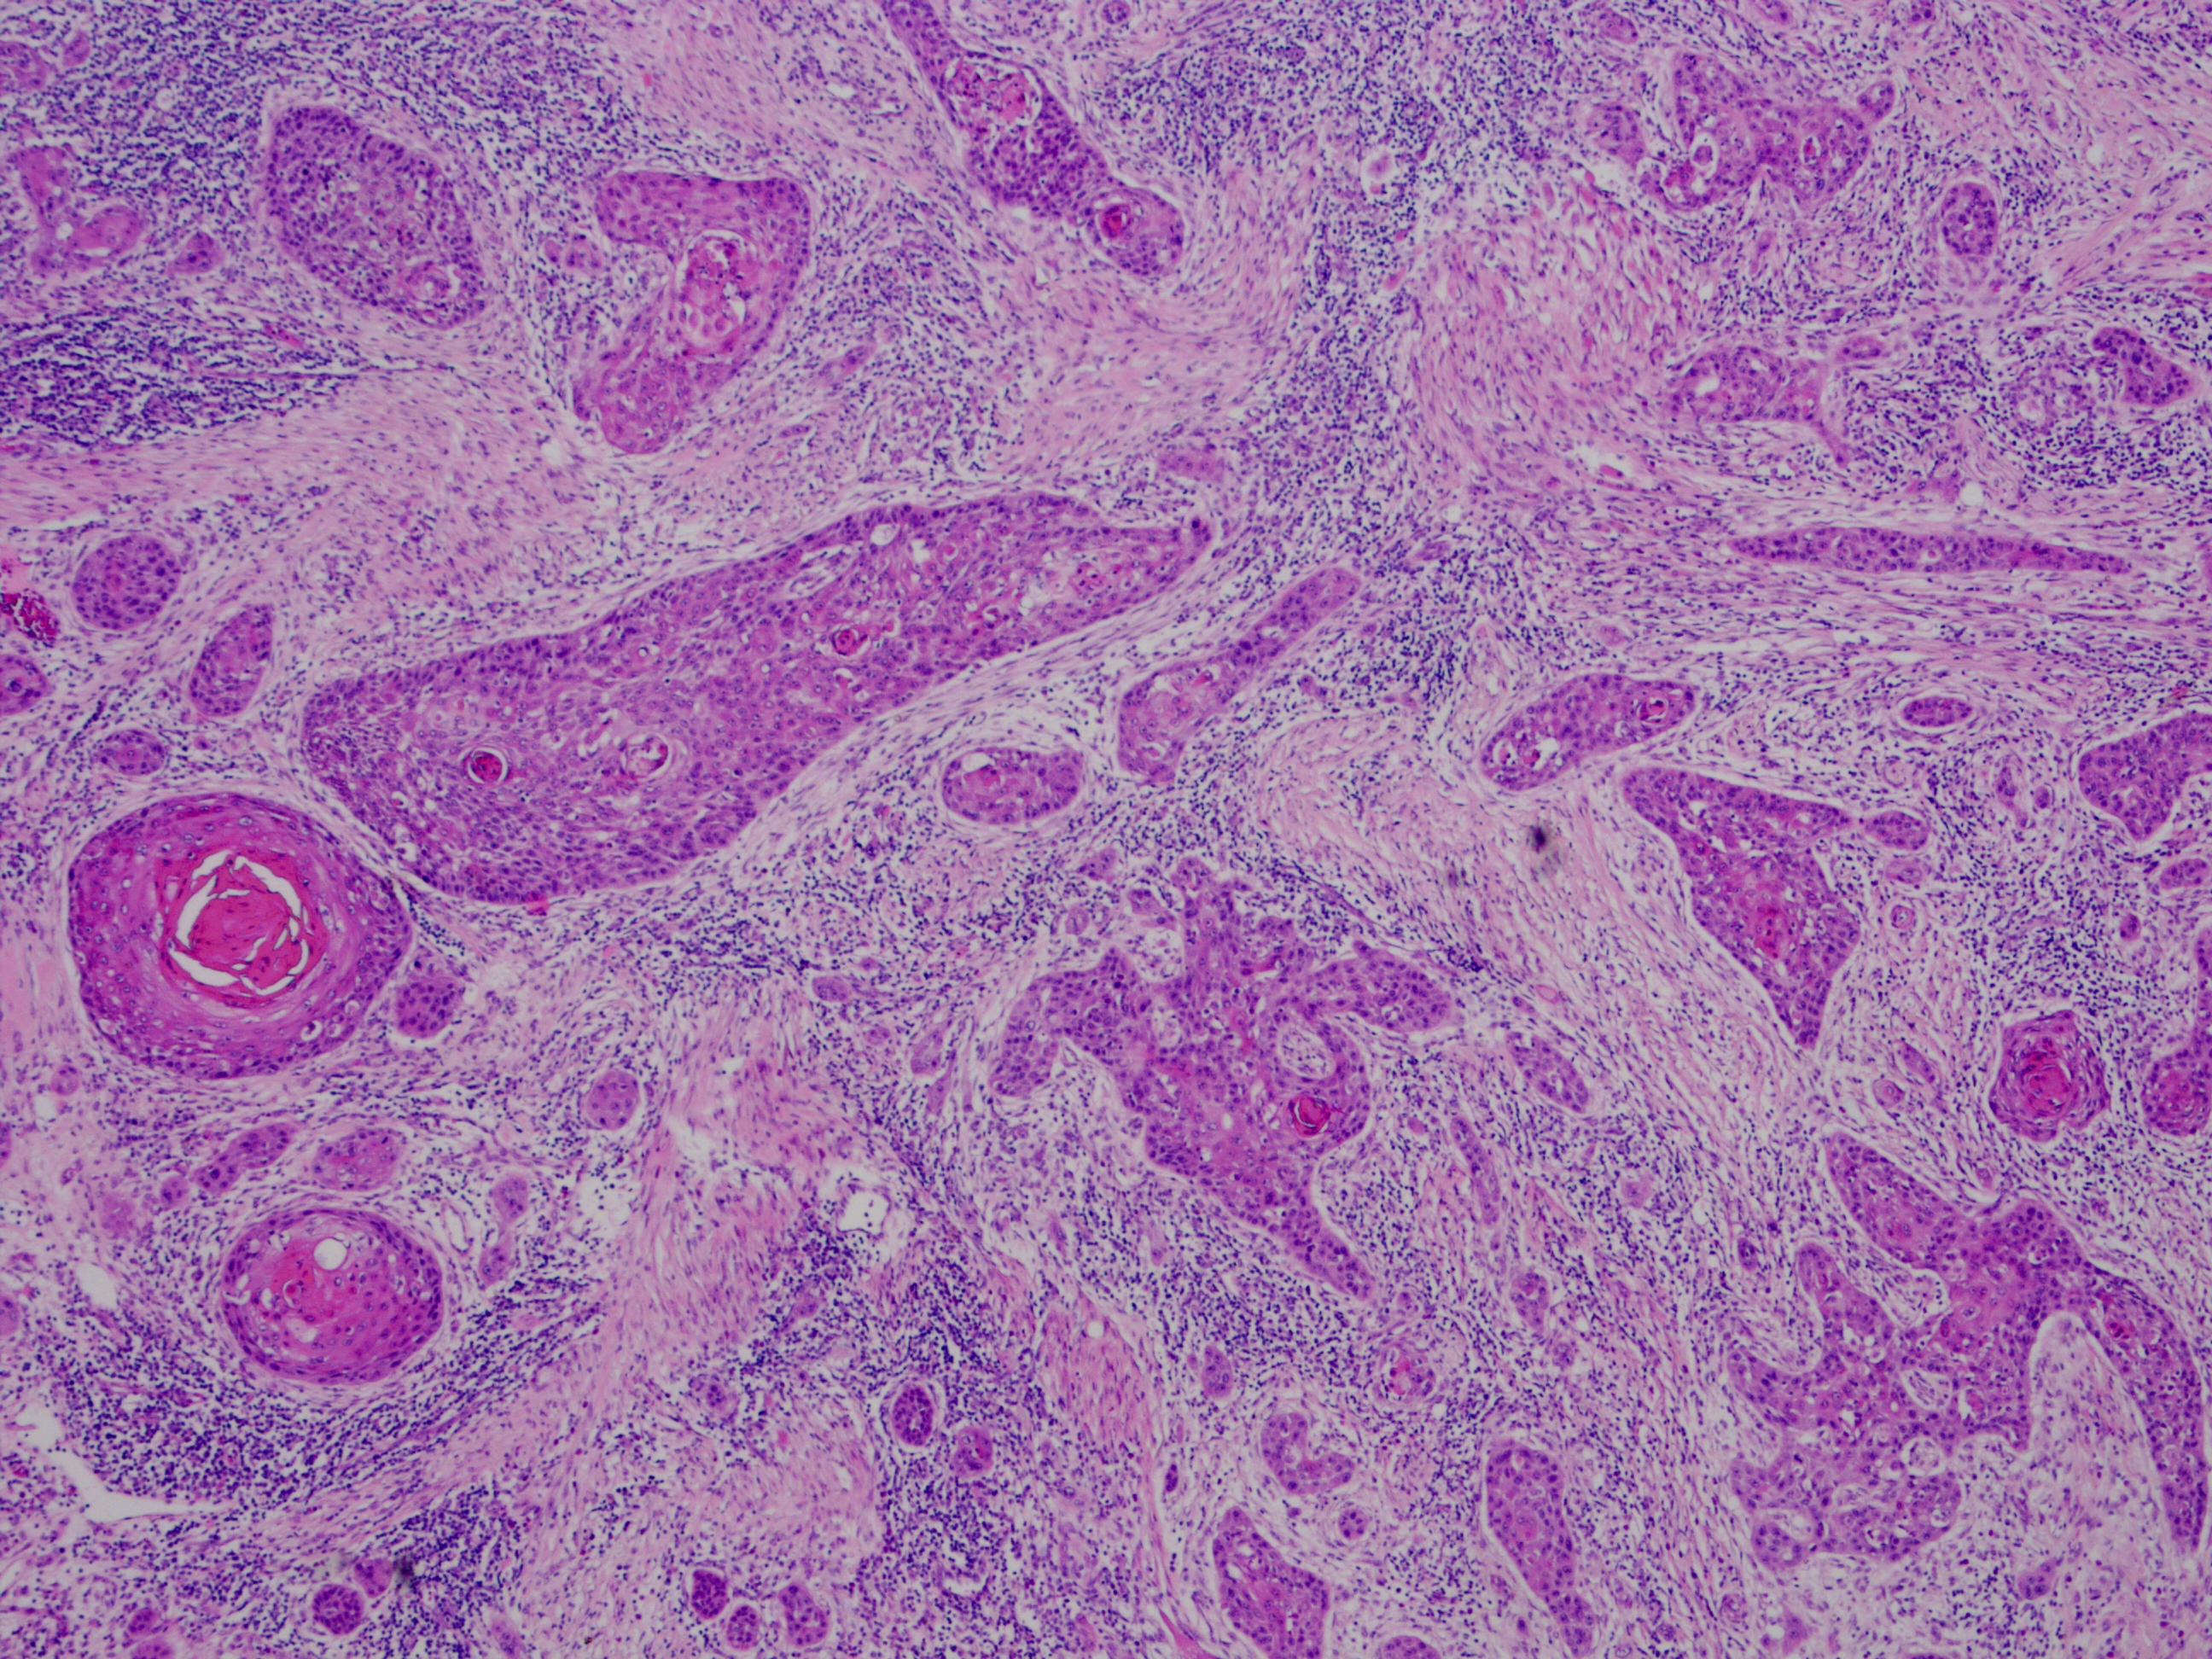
Image 1: H&E stain, total magnification 40×.
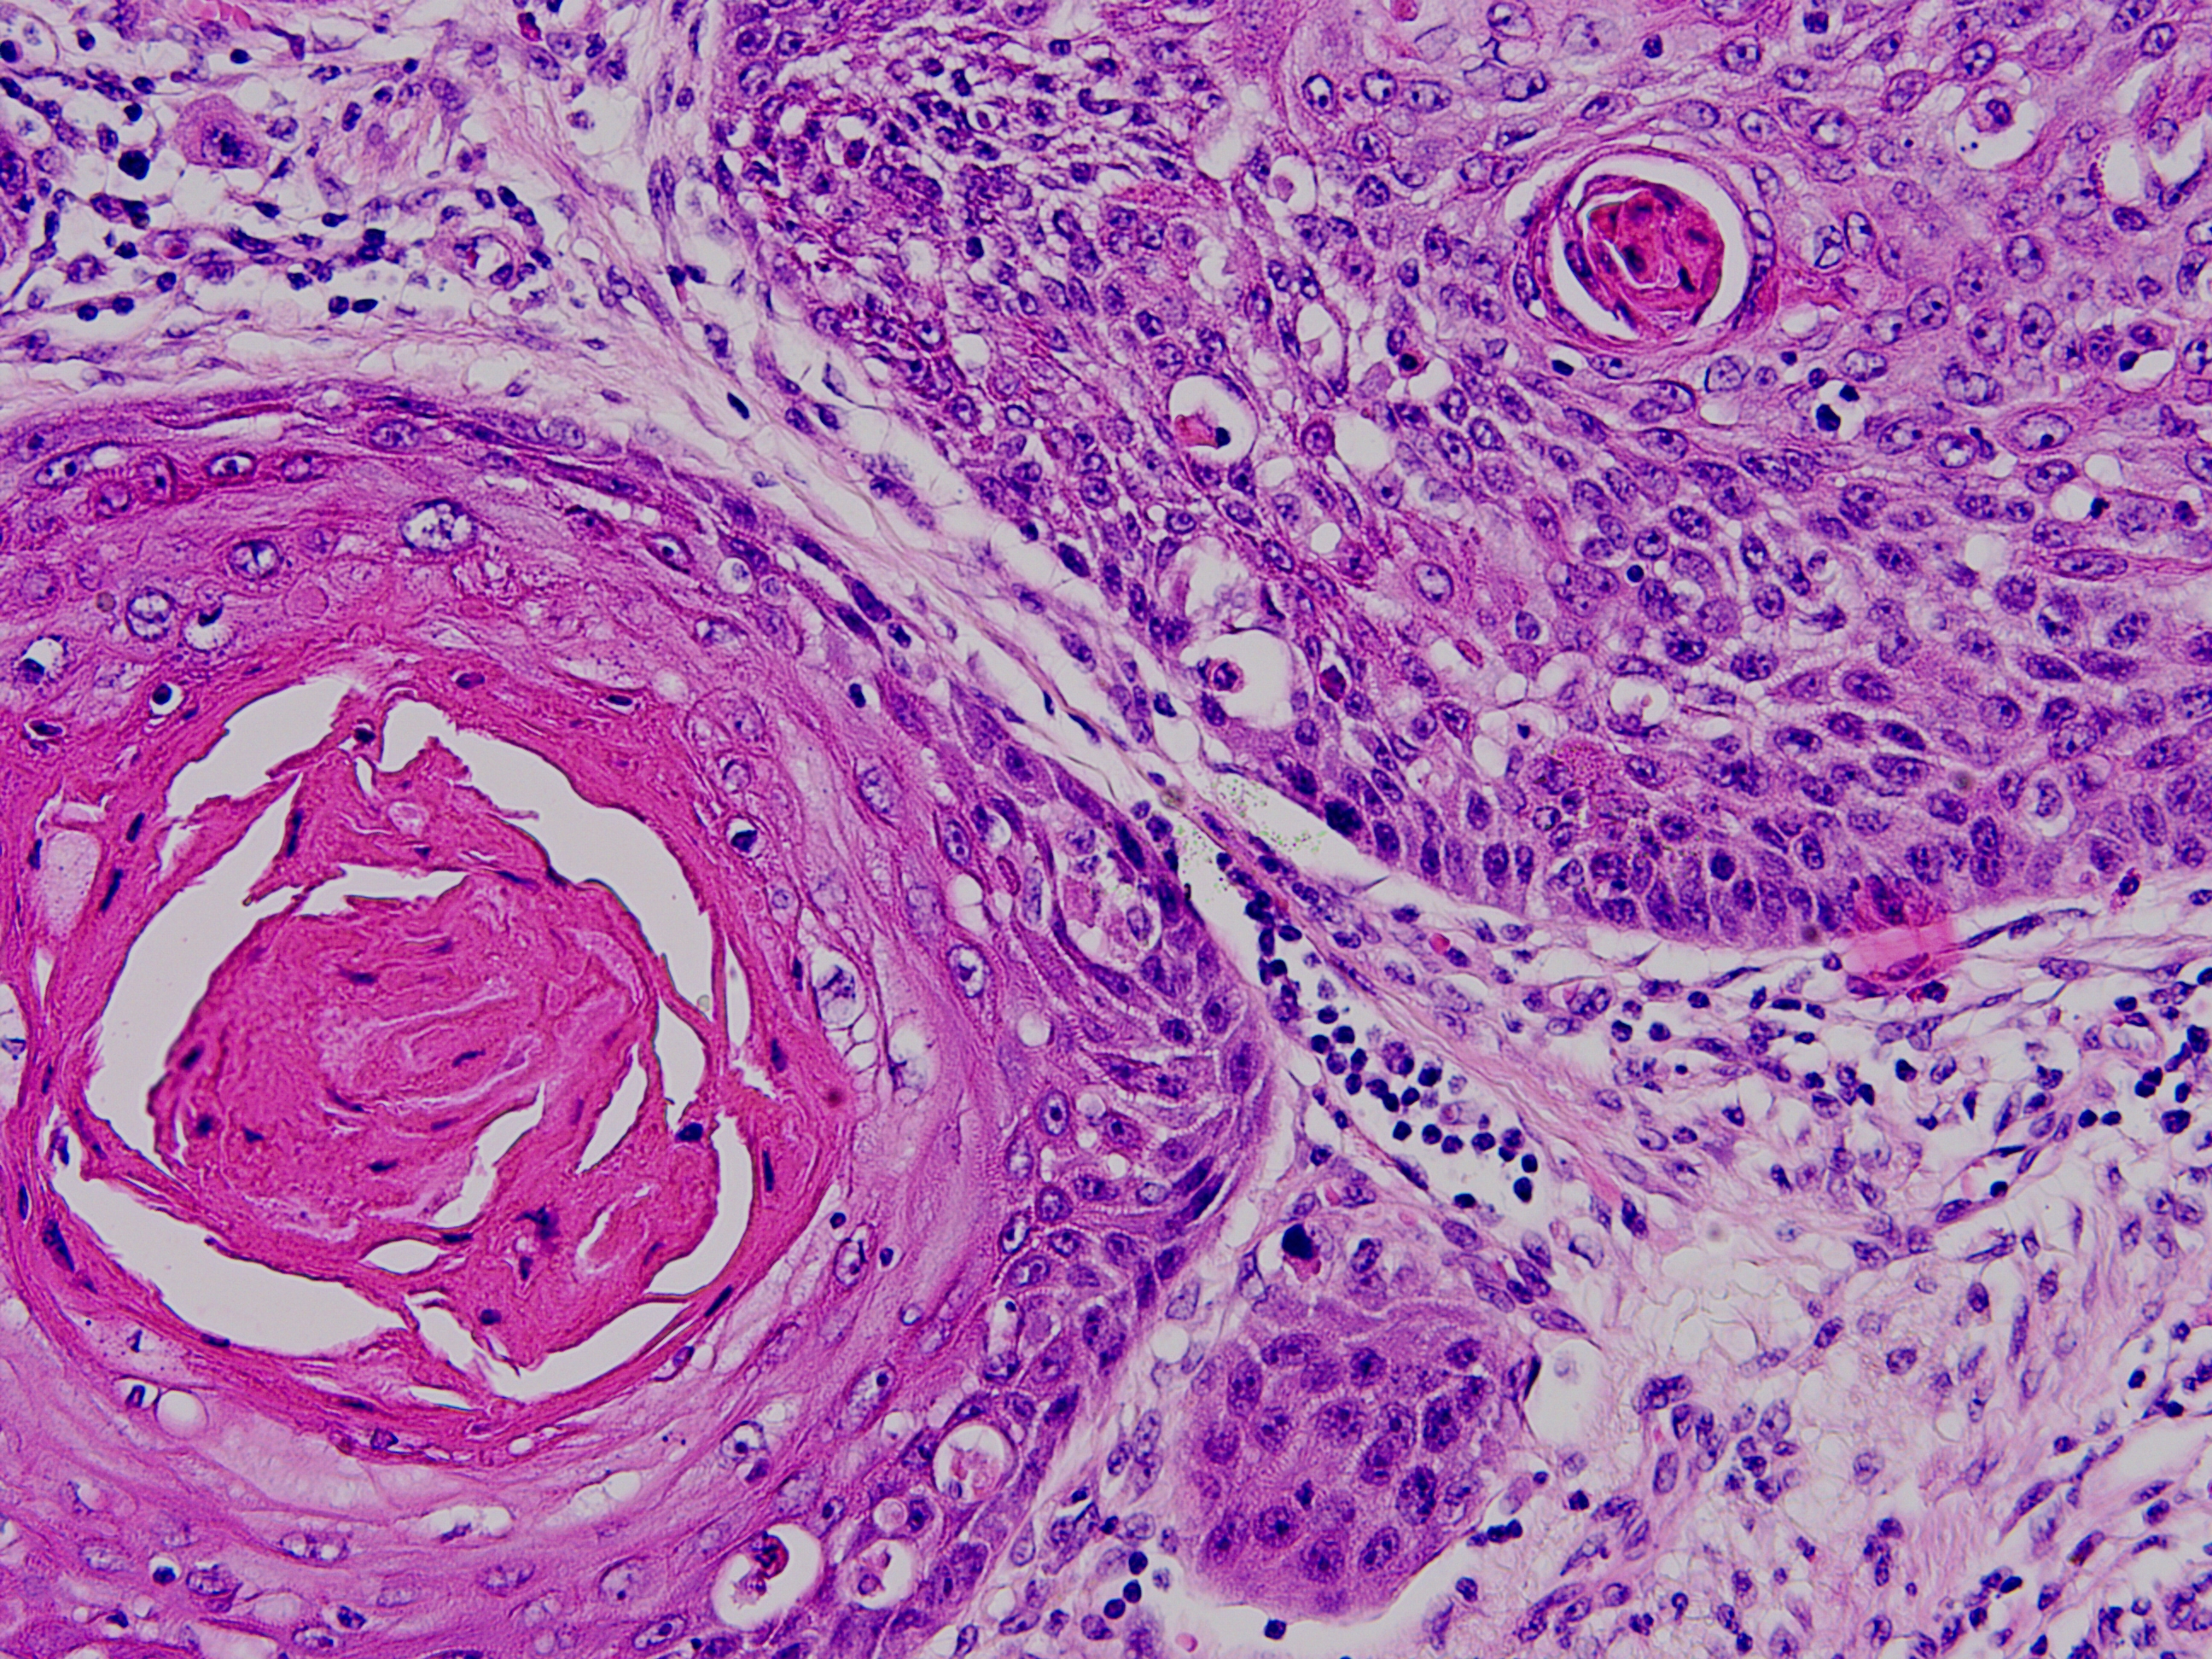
Image 2: H&E stain, total magnification 200×.
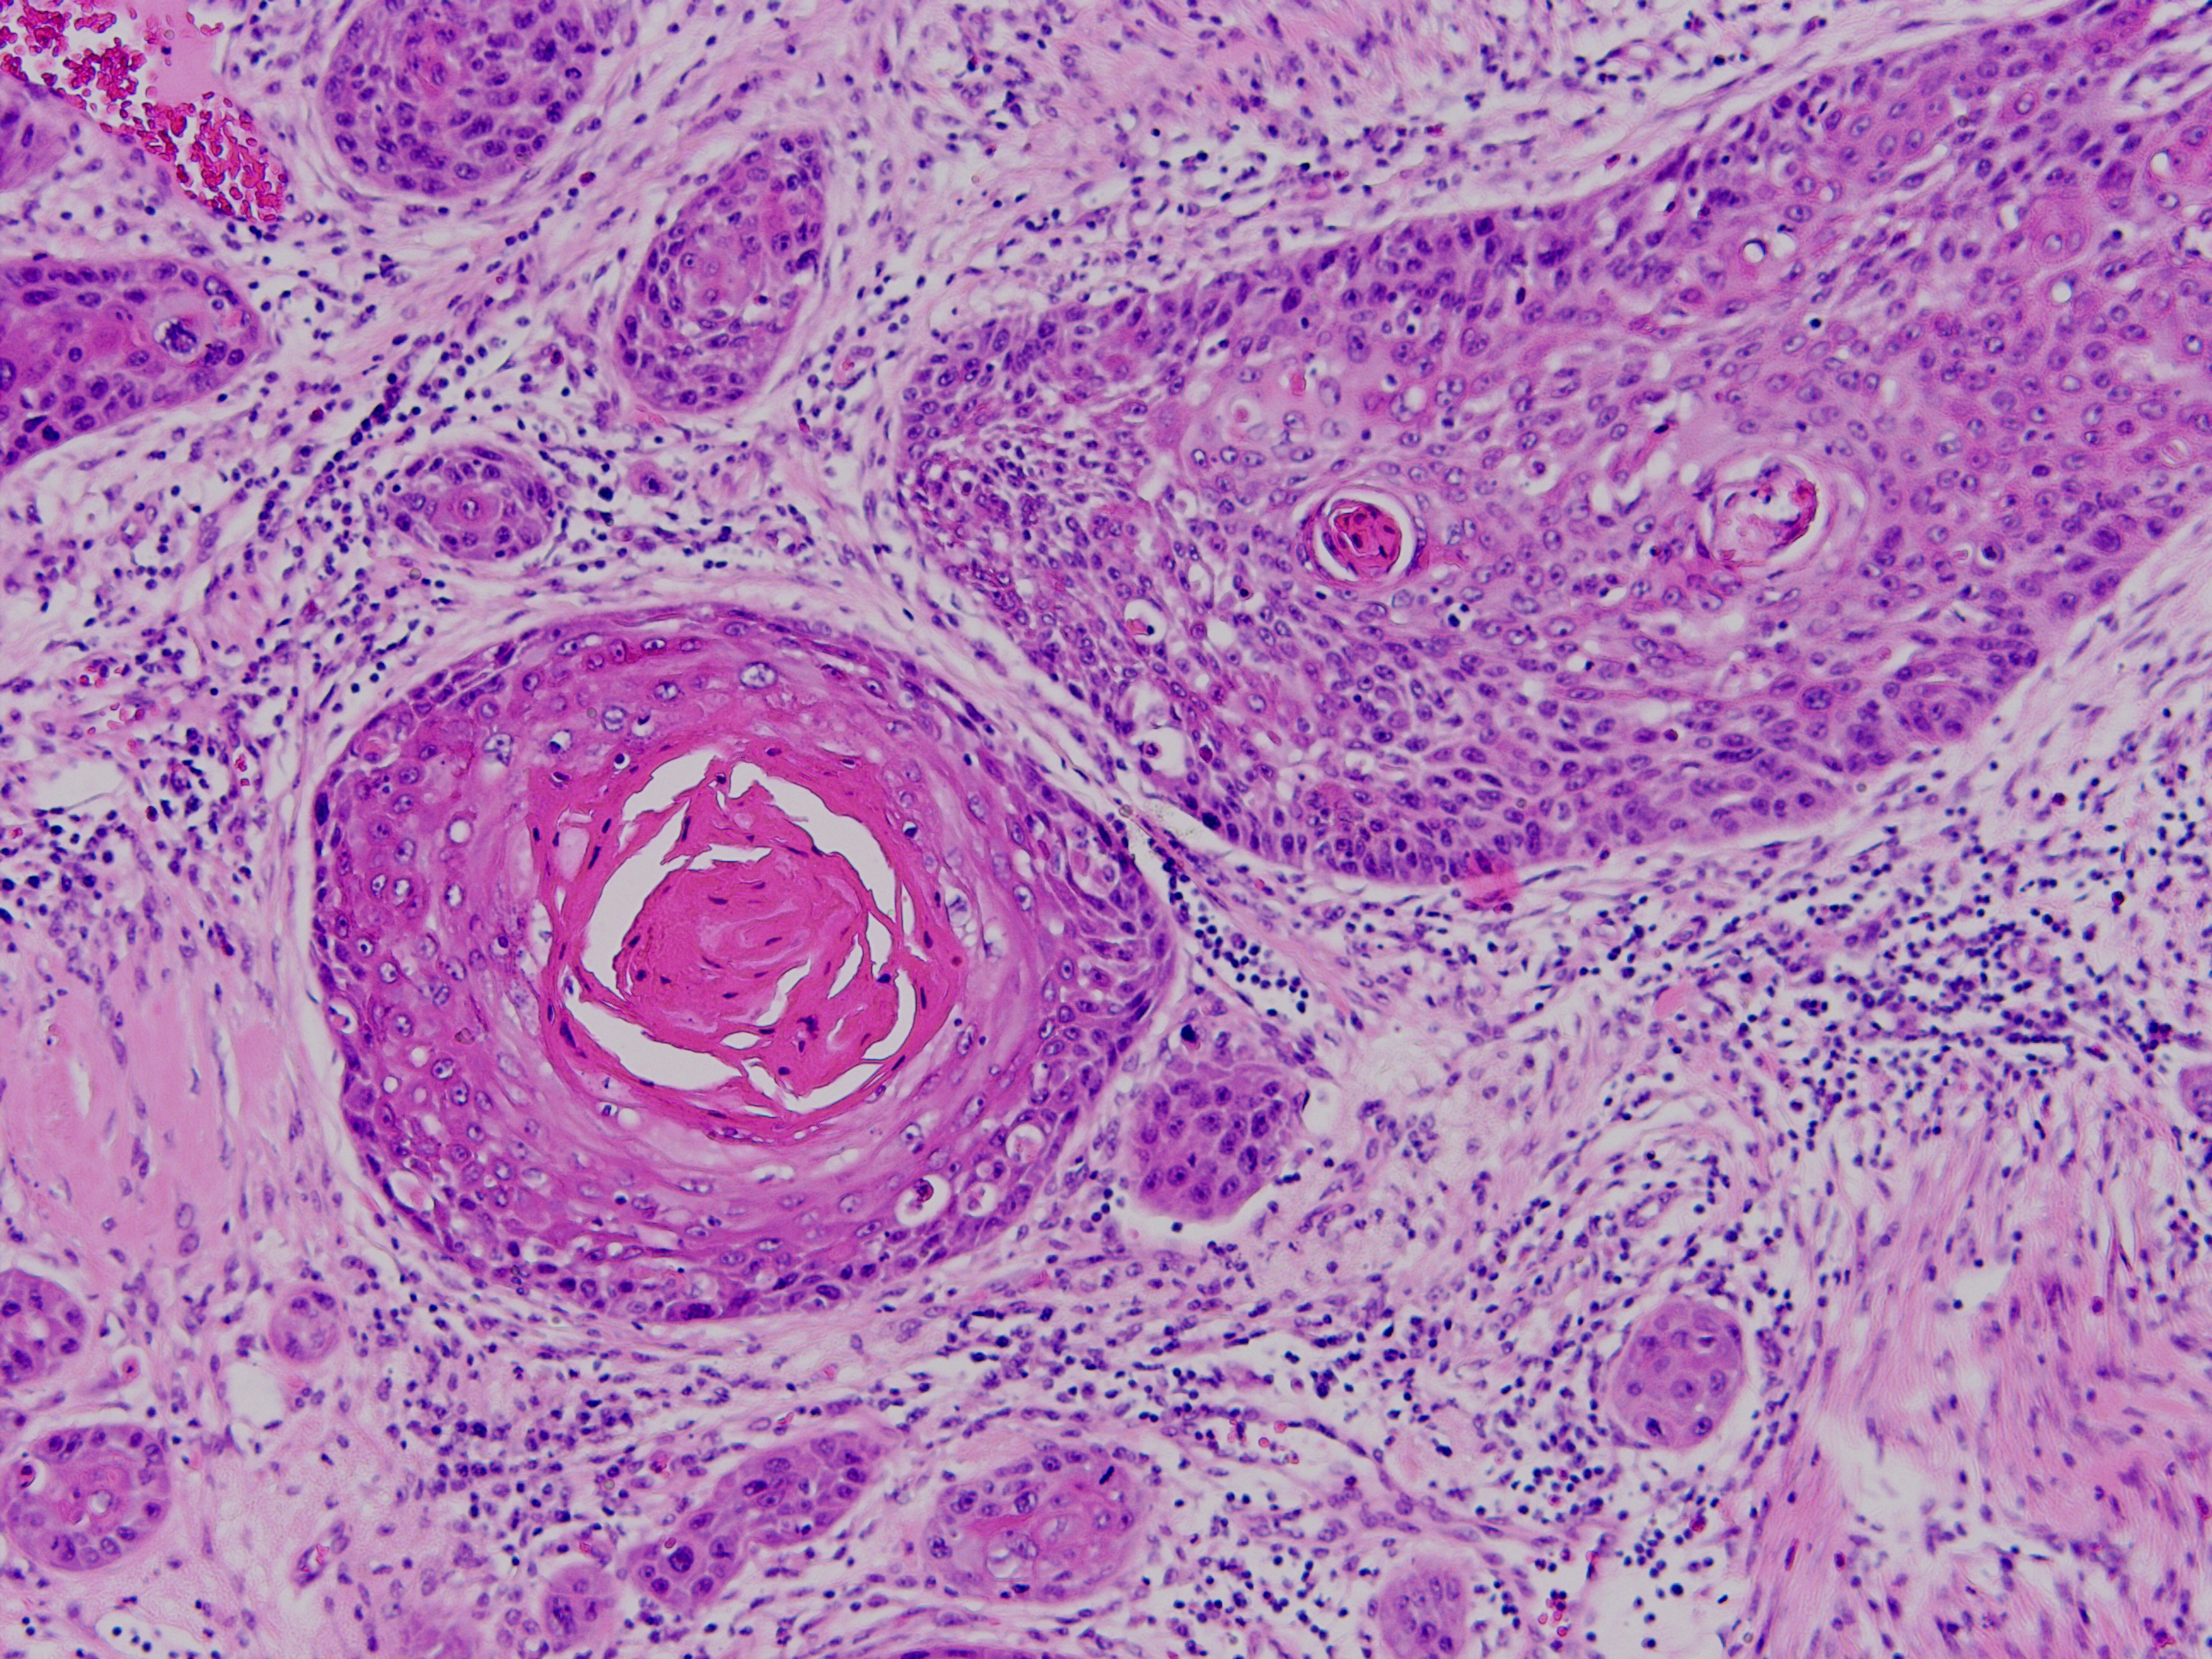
Image 3: H&E stain, total magnification 100×.
Hematoxylin and eosin section from the tongue, with the tumor core photographed through the microscope.
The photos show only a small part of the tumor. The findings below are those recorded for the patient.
The diagnosis is squamous cell carcinoma, moderately differentiated. The record also documents regional lymph node metastasis. No evidence of perineural invasion (PNI) or intravascular tumor emboli is recorded. The surgical margin was recorded as negative.